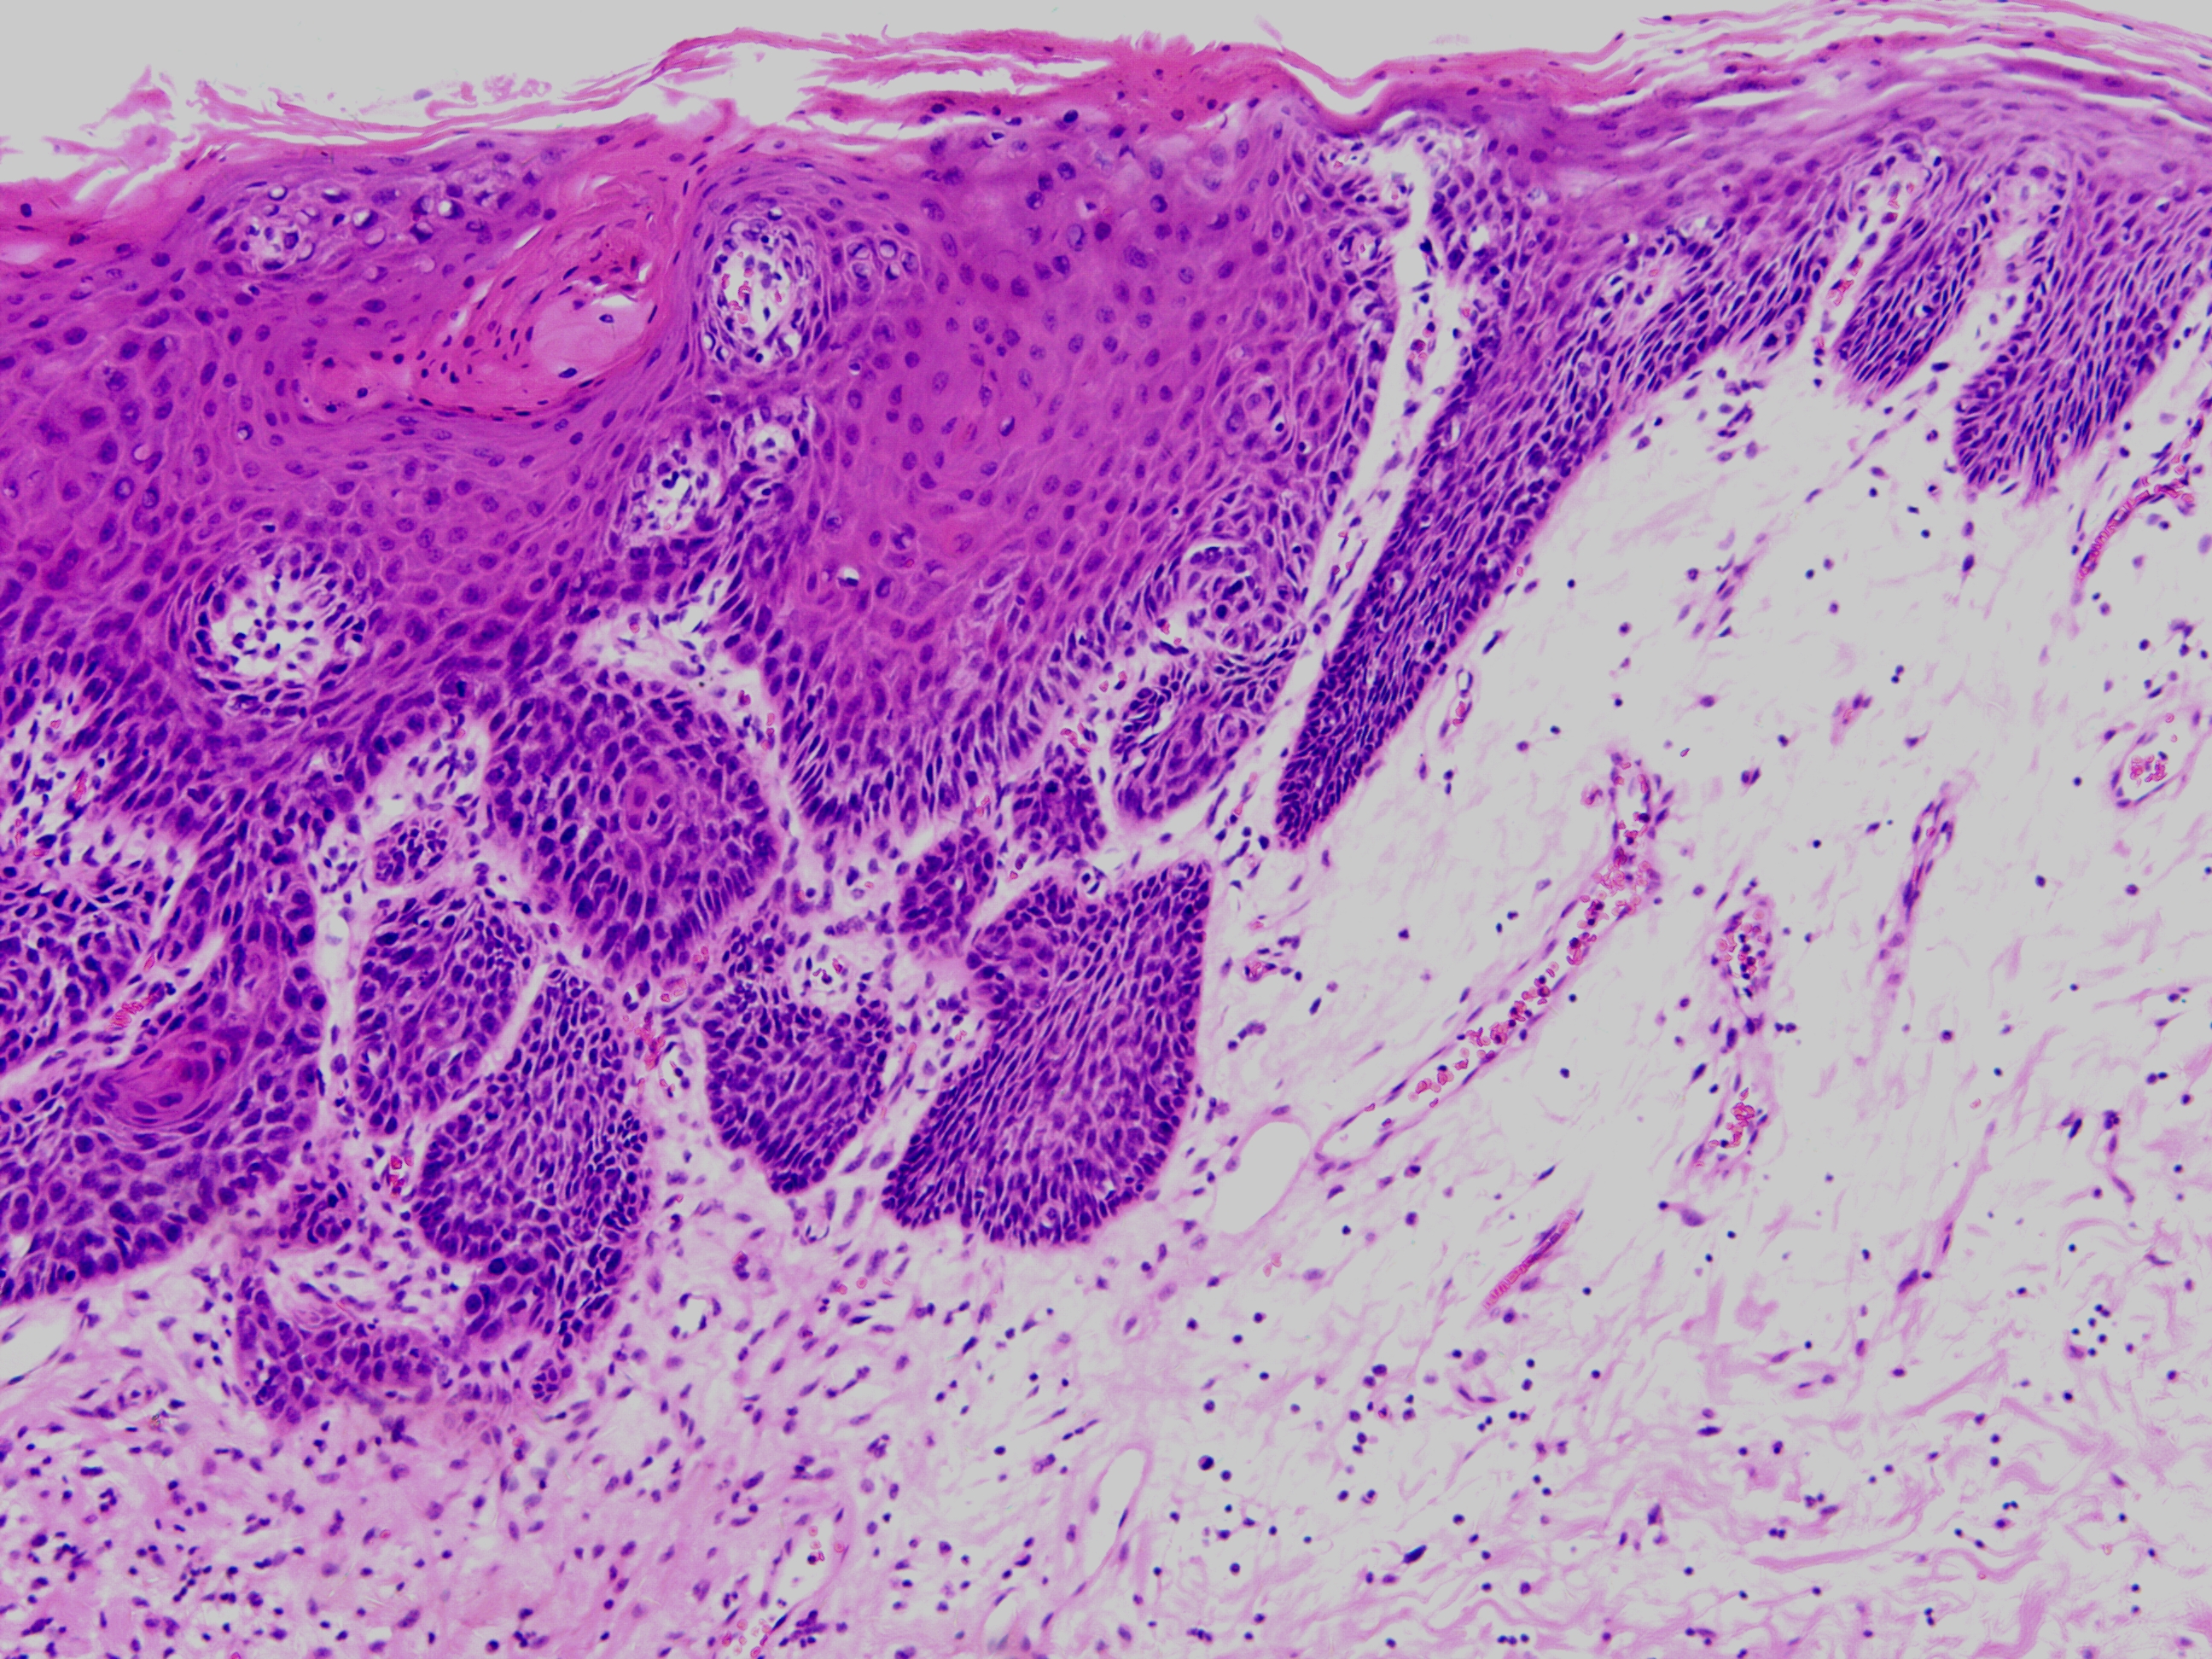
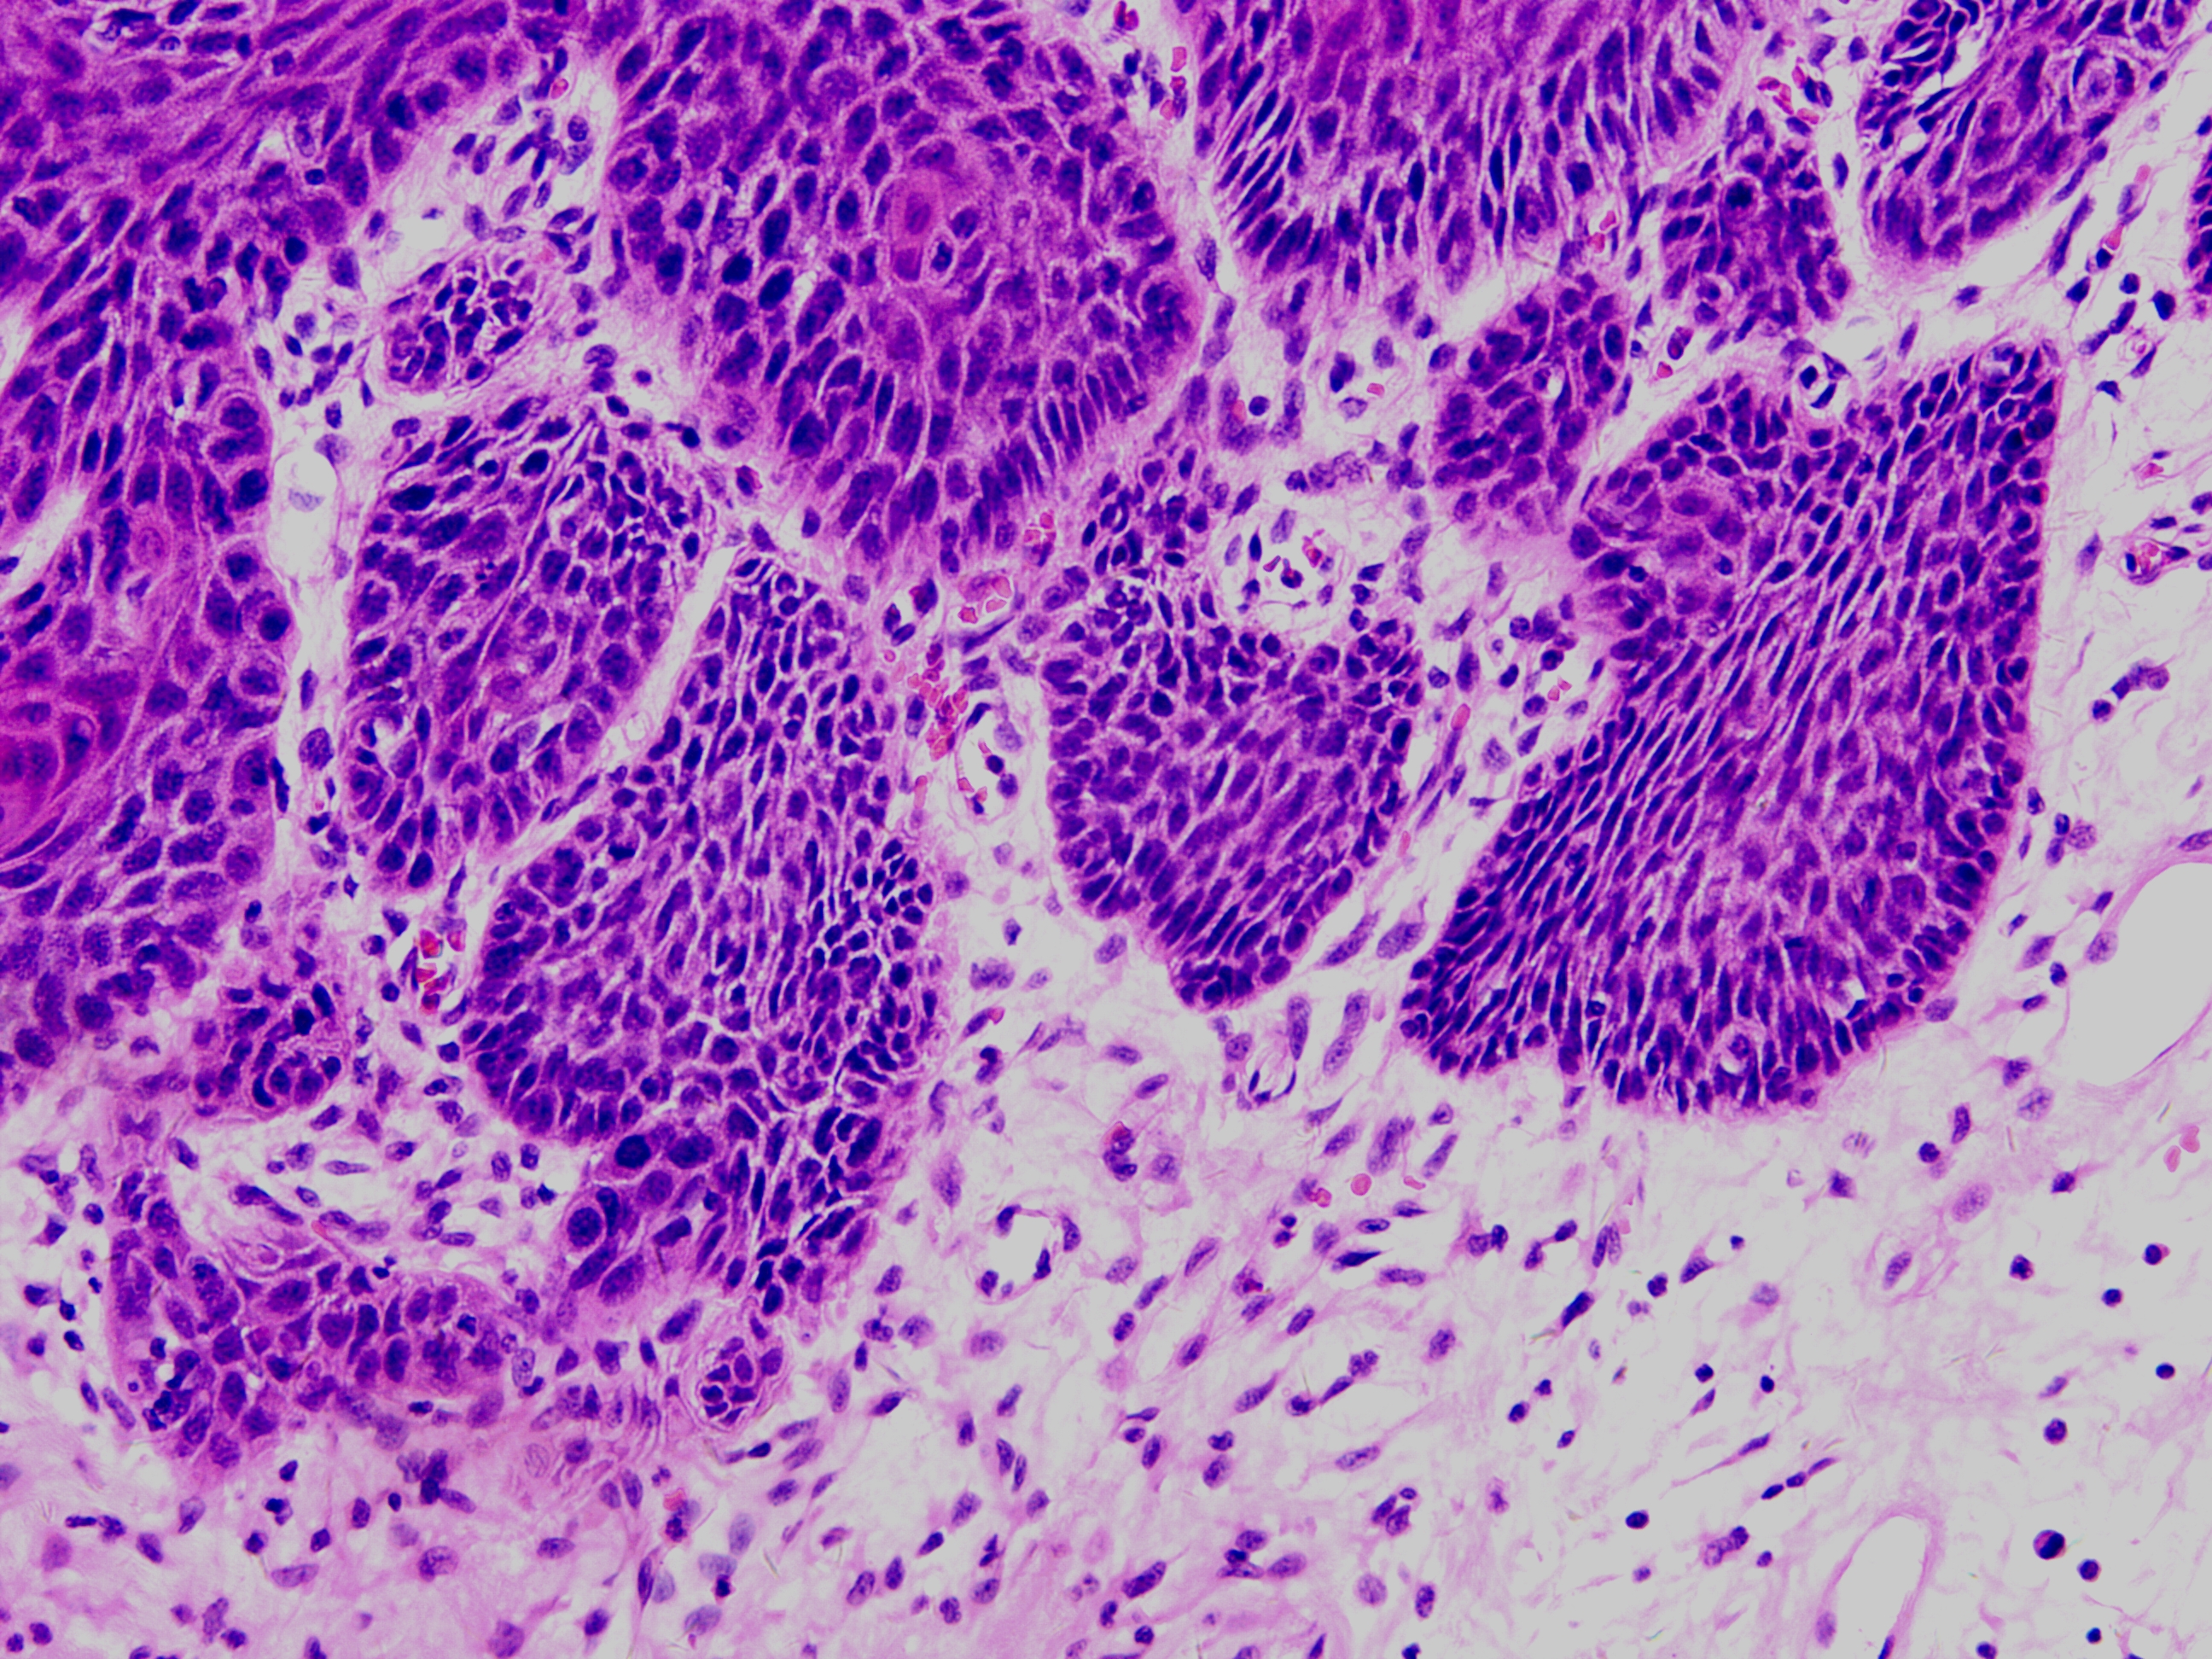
Two microscope photos: a lesion removed from the tongue, stained with H&E, showing the lesion.
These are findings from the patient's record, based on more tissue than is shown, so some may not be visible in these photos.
Pathology gave a diagnosis of well differentiated oral squamous cell carcinoma. No evidence of perineural invasion, vascular invasion or lymph node metastasis is recorded. The resection margin was recorded as negative.